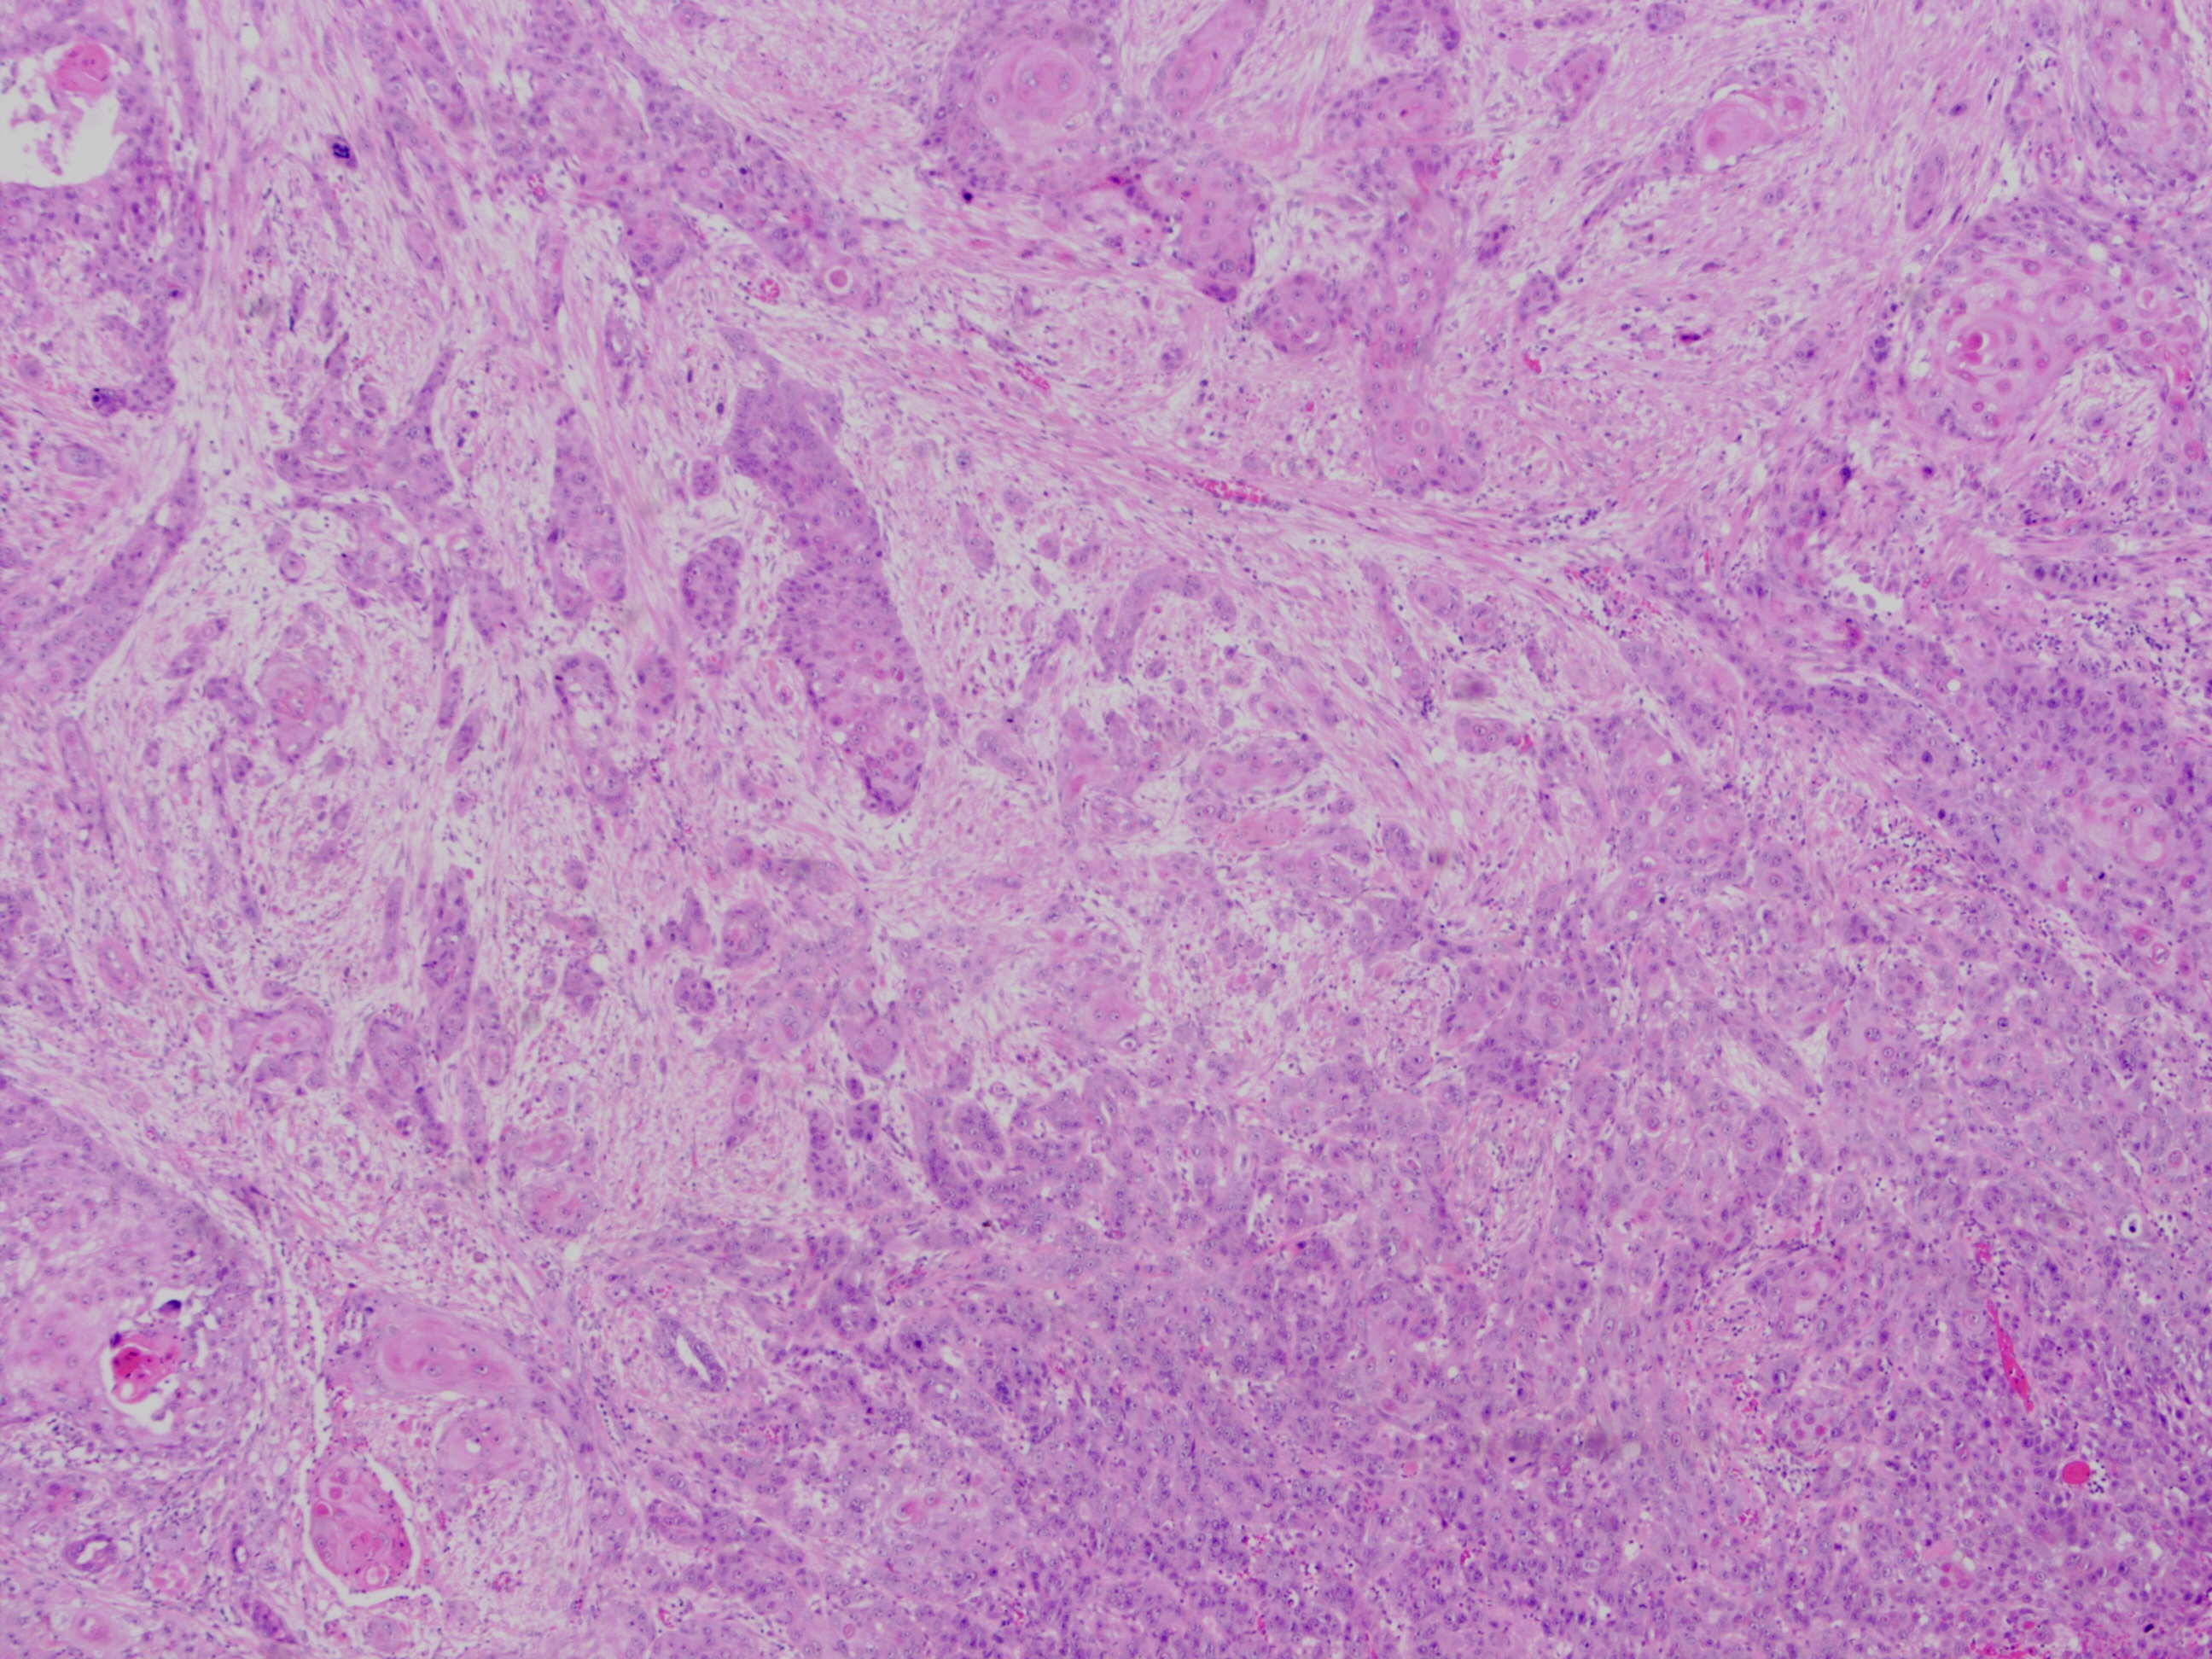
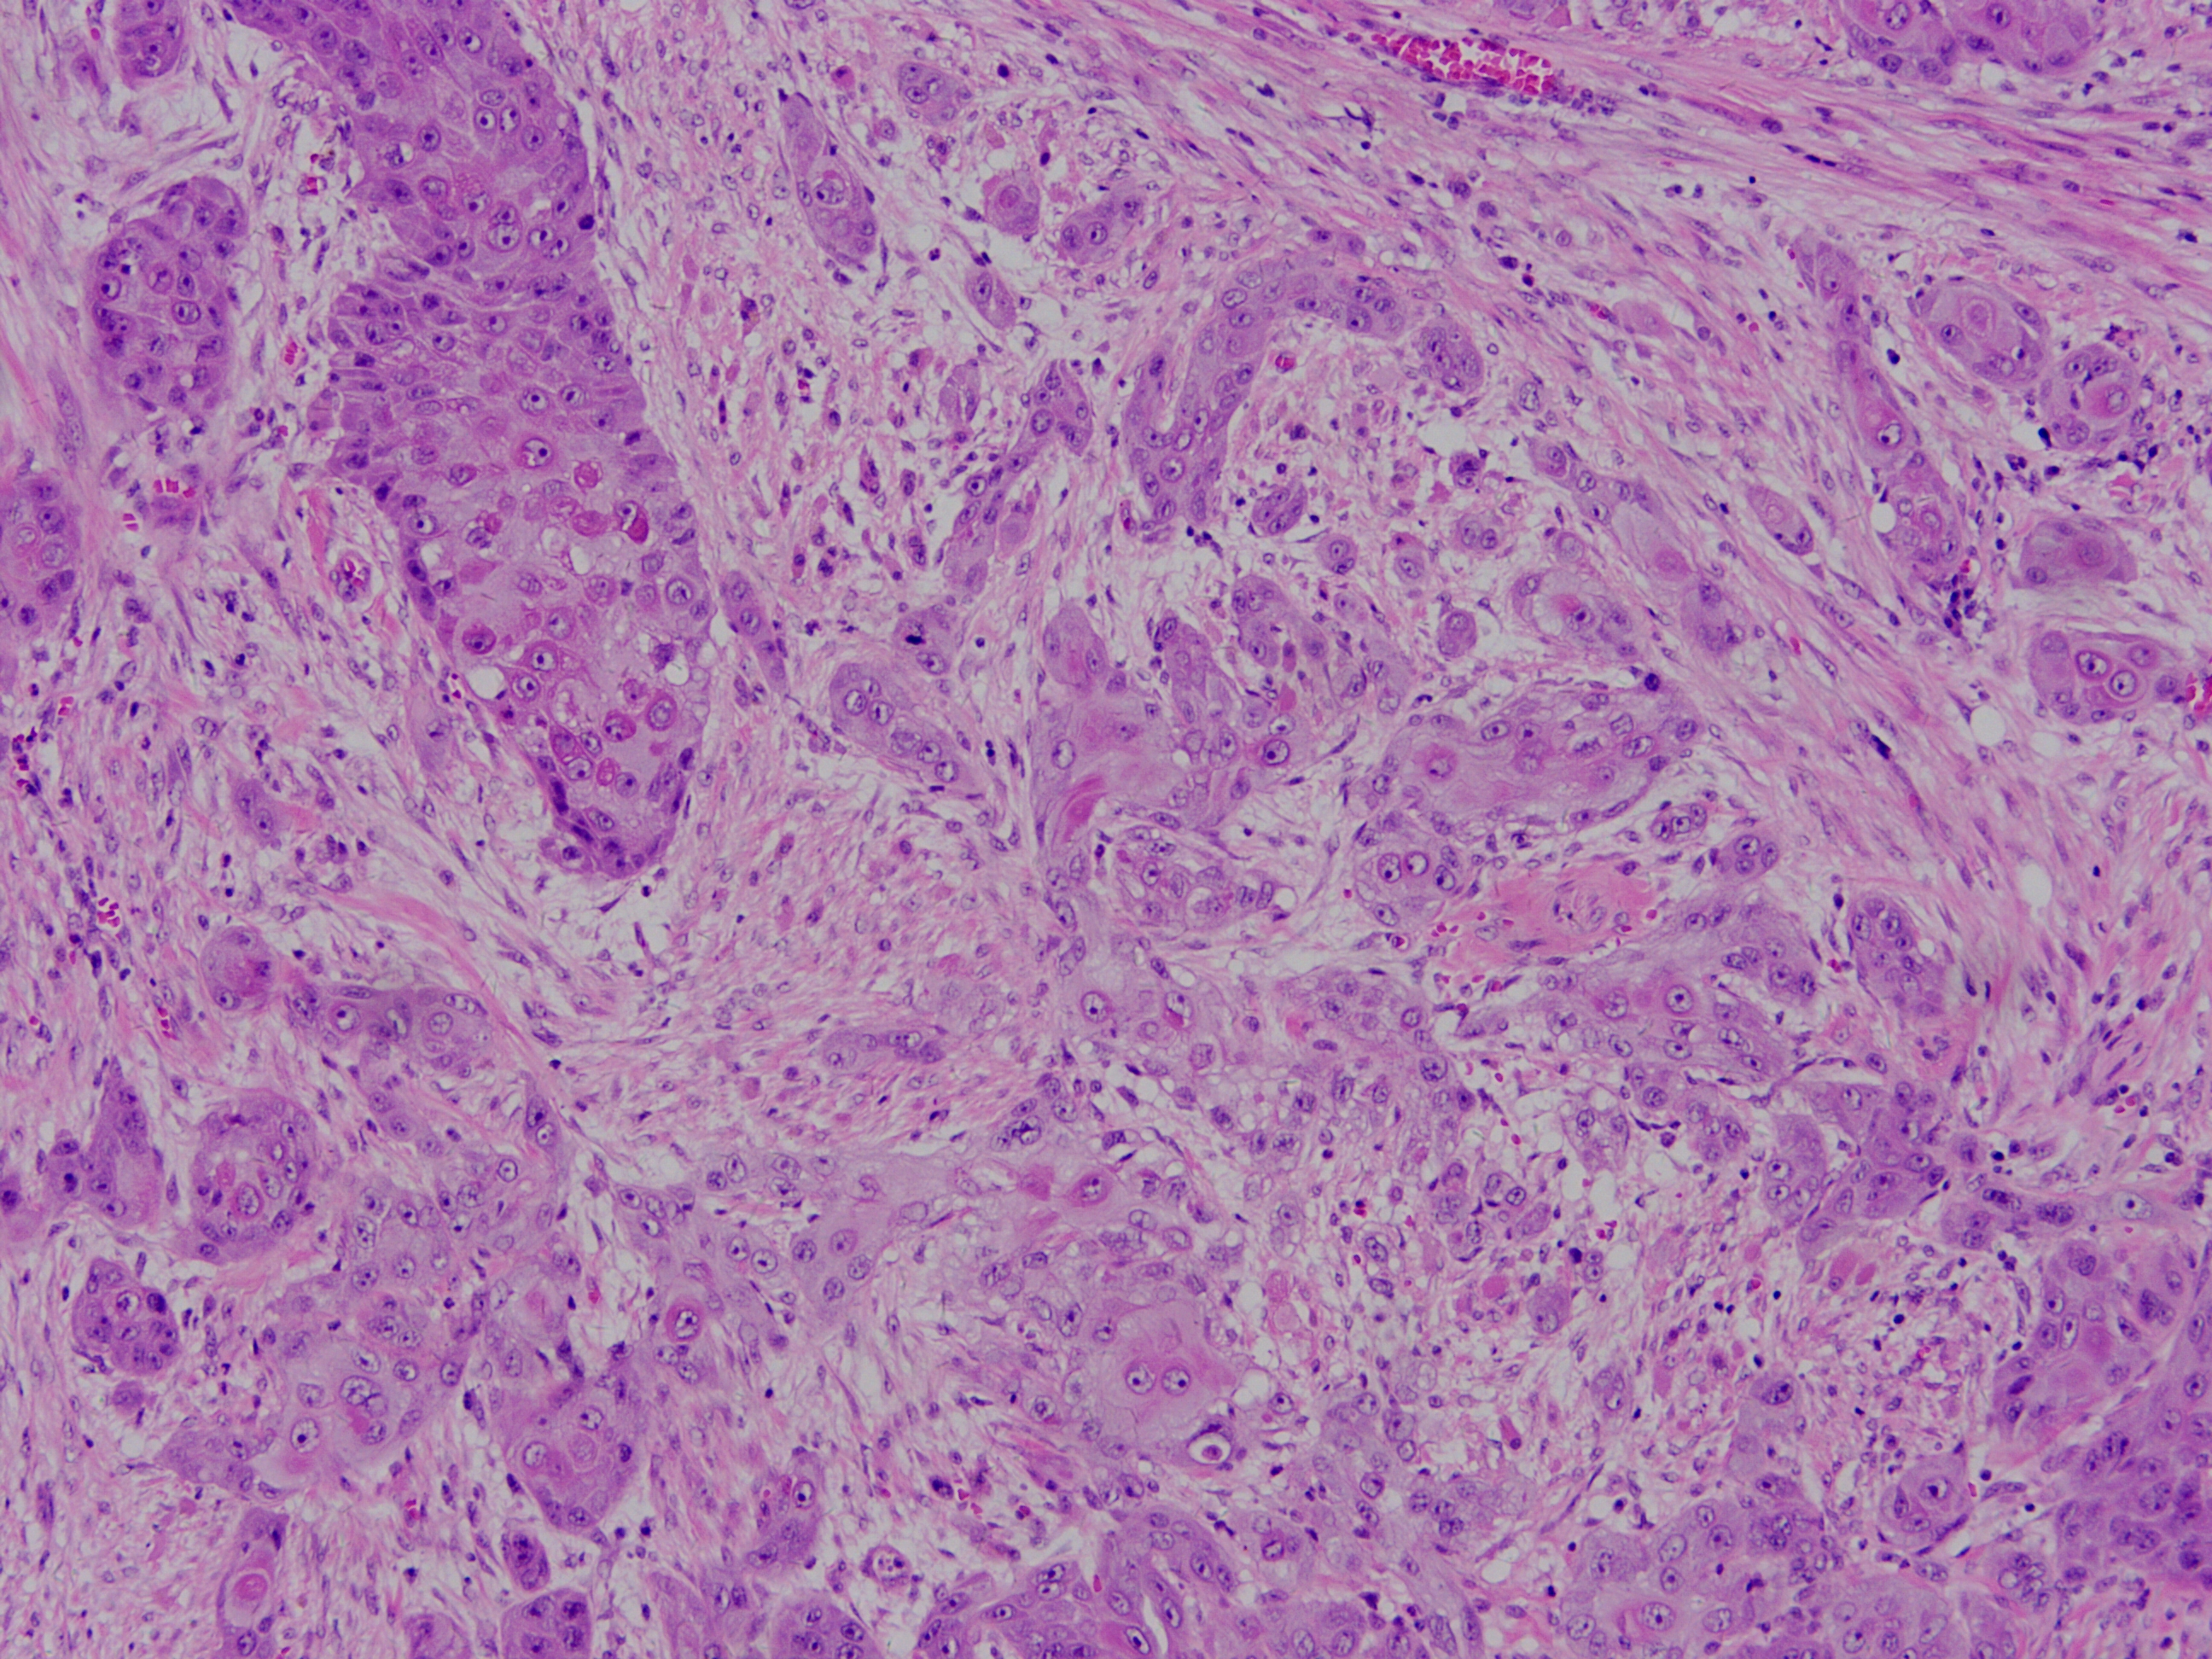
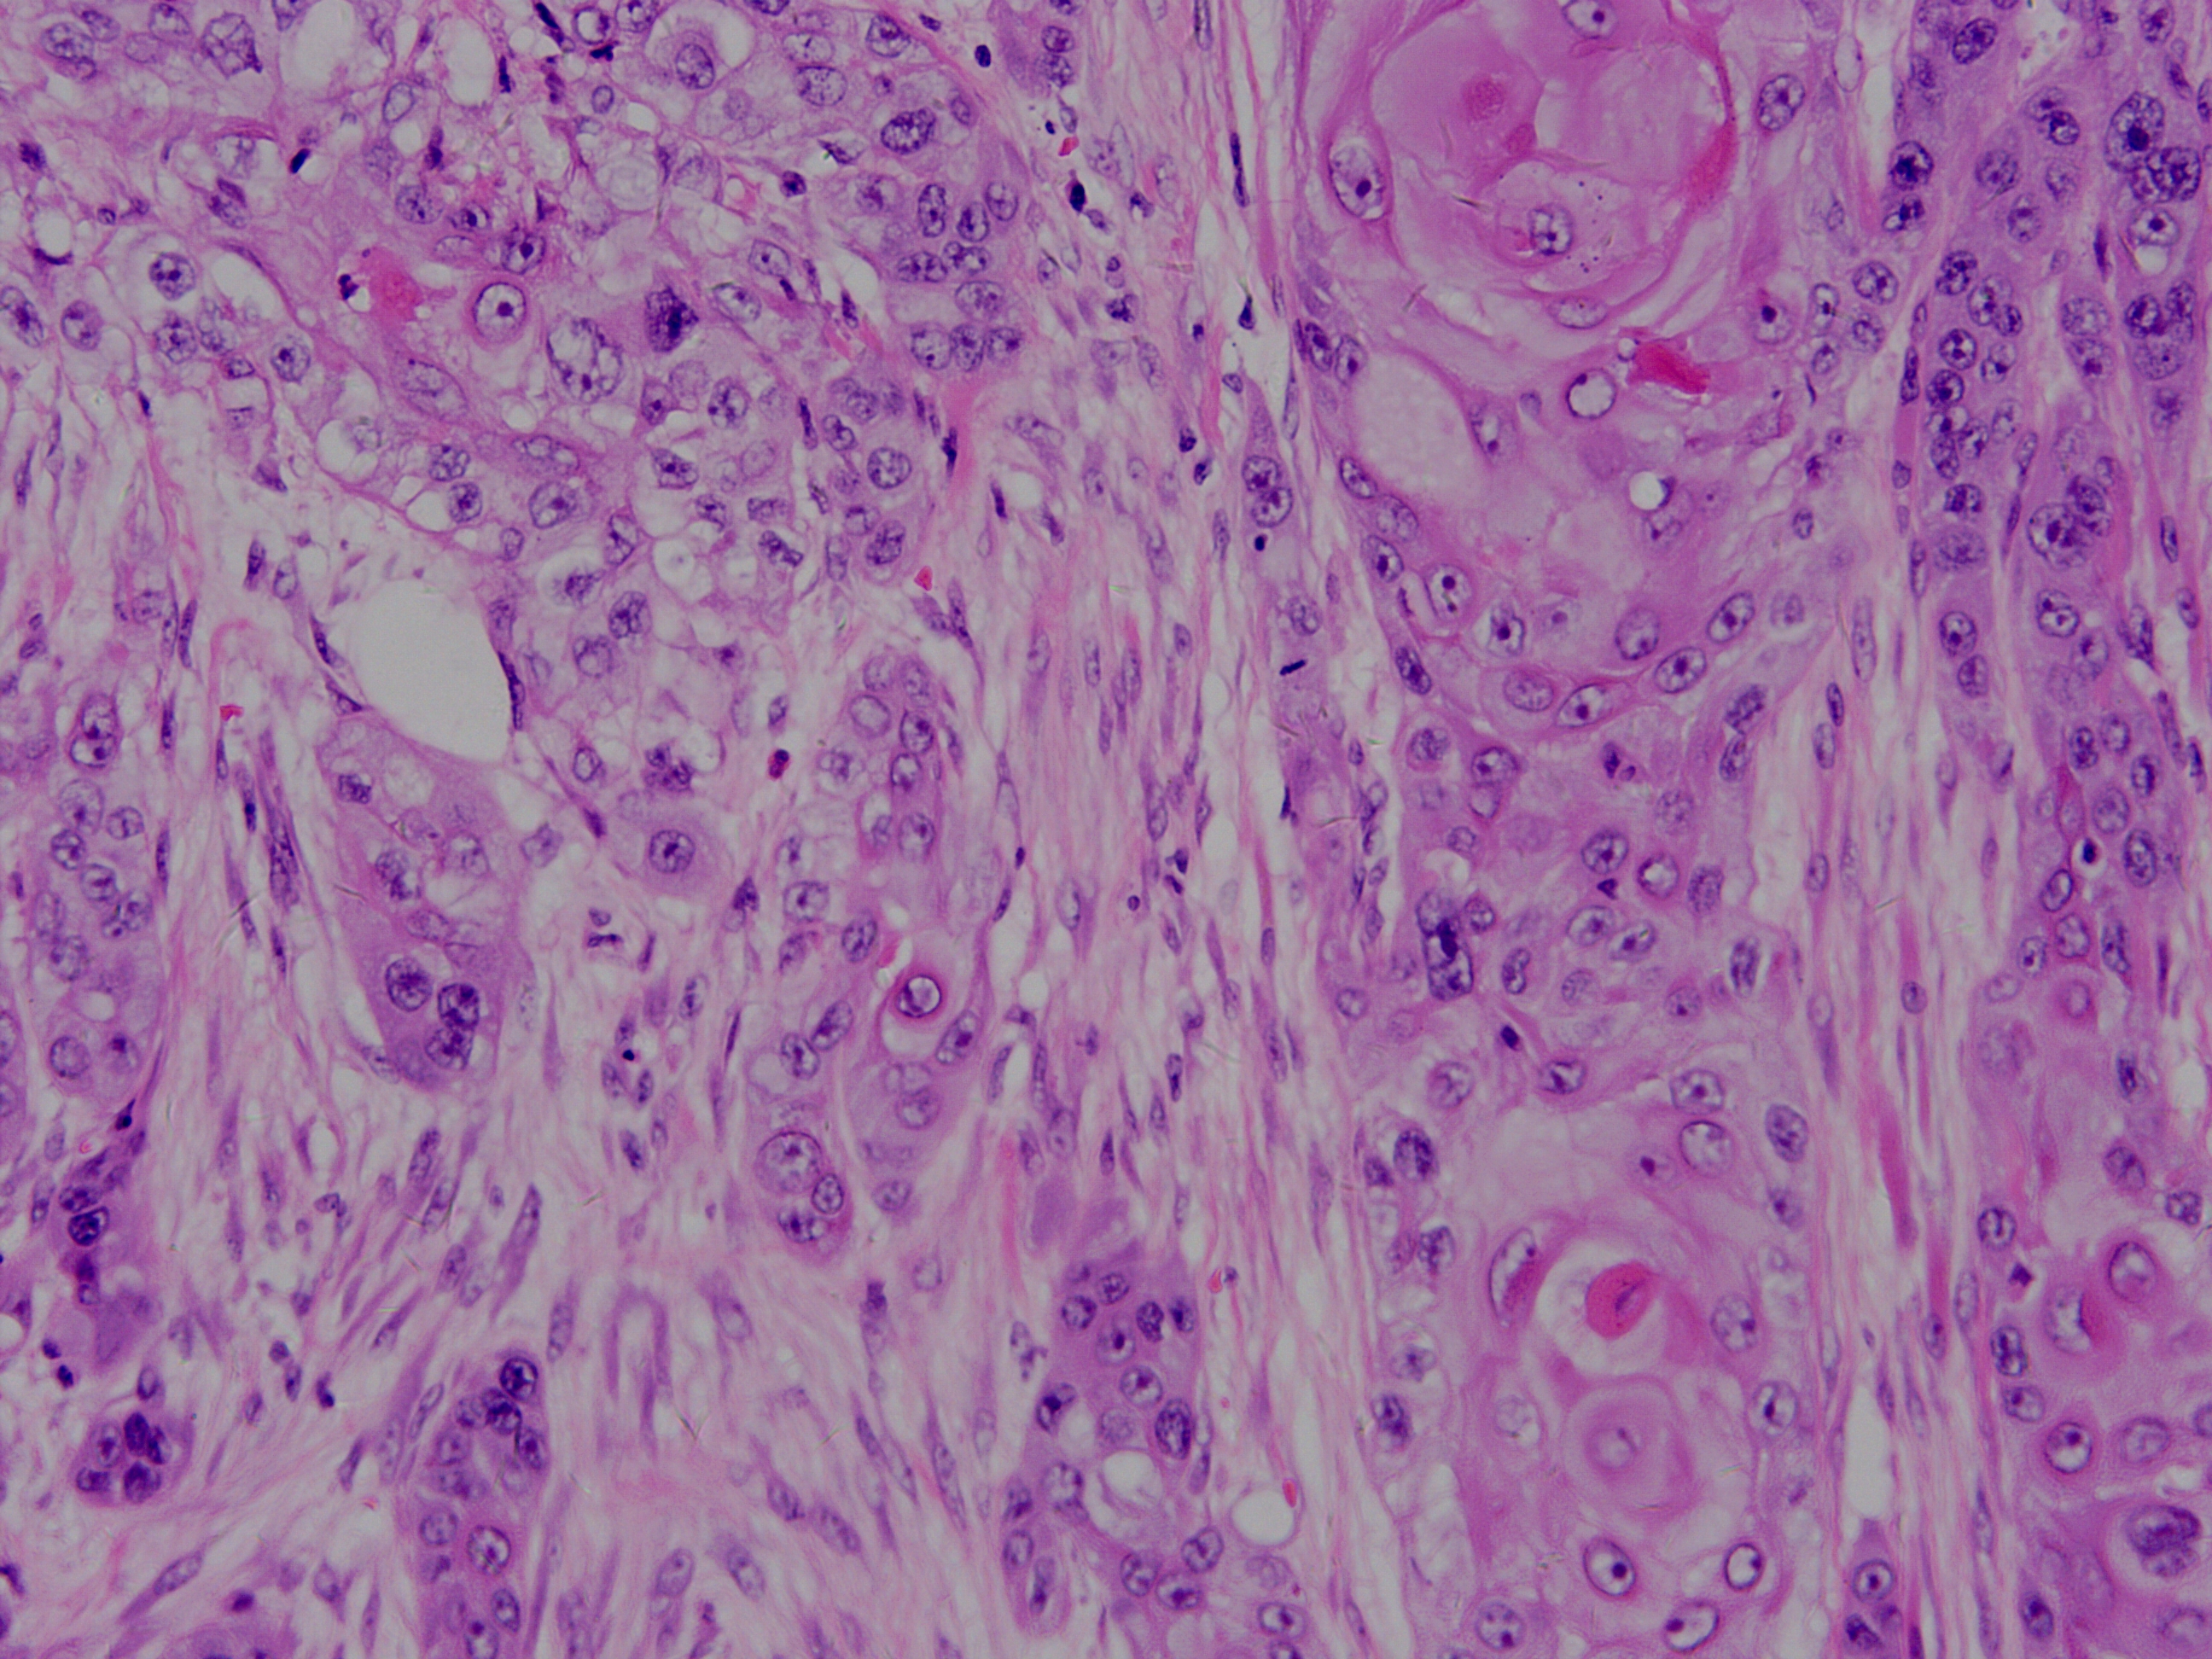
Three microscope photos: a lesion removed from the tongue, stained with H&E, showing the central part of the tumor.
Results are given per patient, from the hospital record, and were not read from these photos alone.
The patient's tumor was reported as squamous cell carcinoma (SCC), moderately differentiated. The record notes metastasis to head and neck lymph nodes. No evidence of perineural invasion or vascular invasion is recorded. The resection margin was clear of tumor.